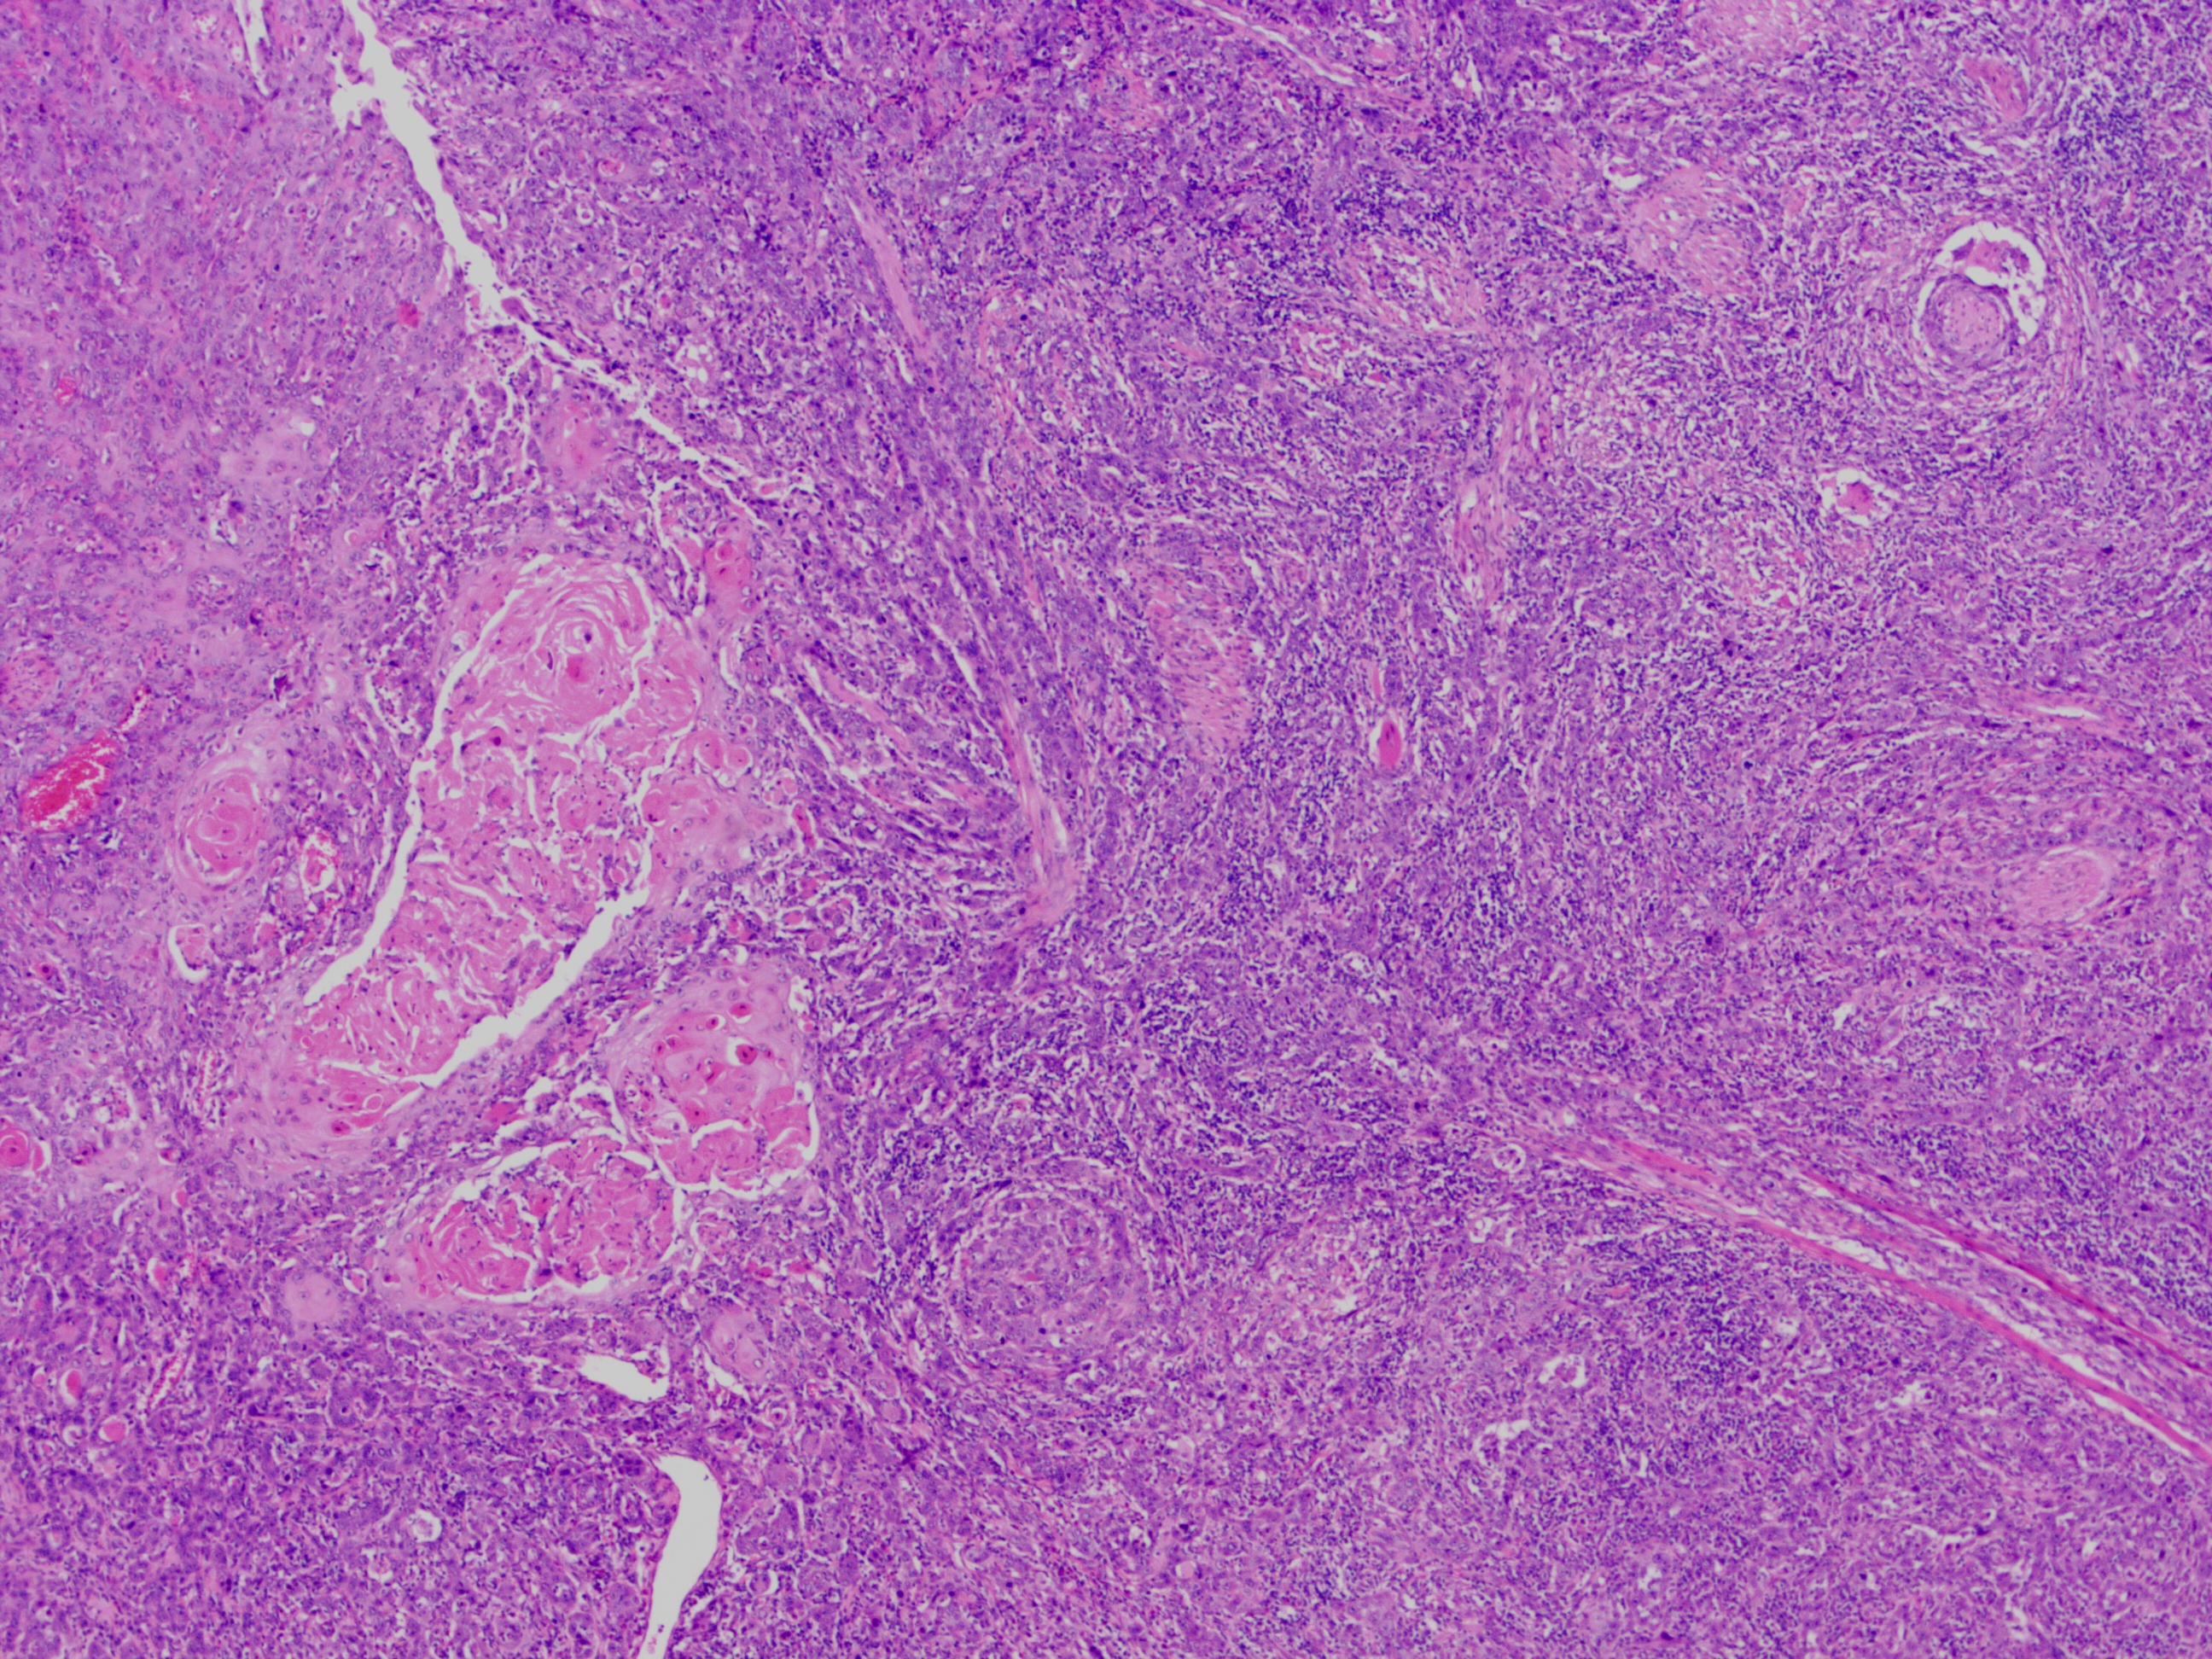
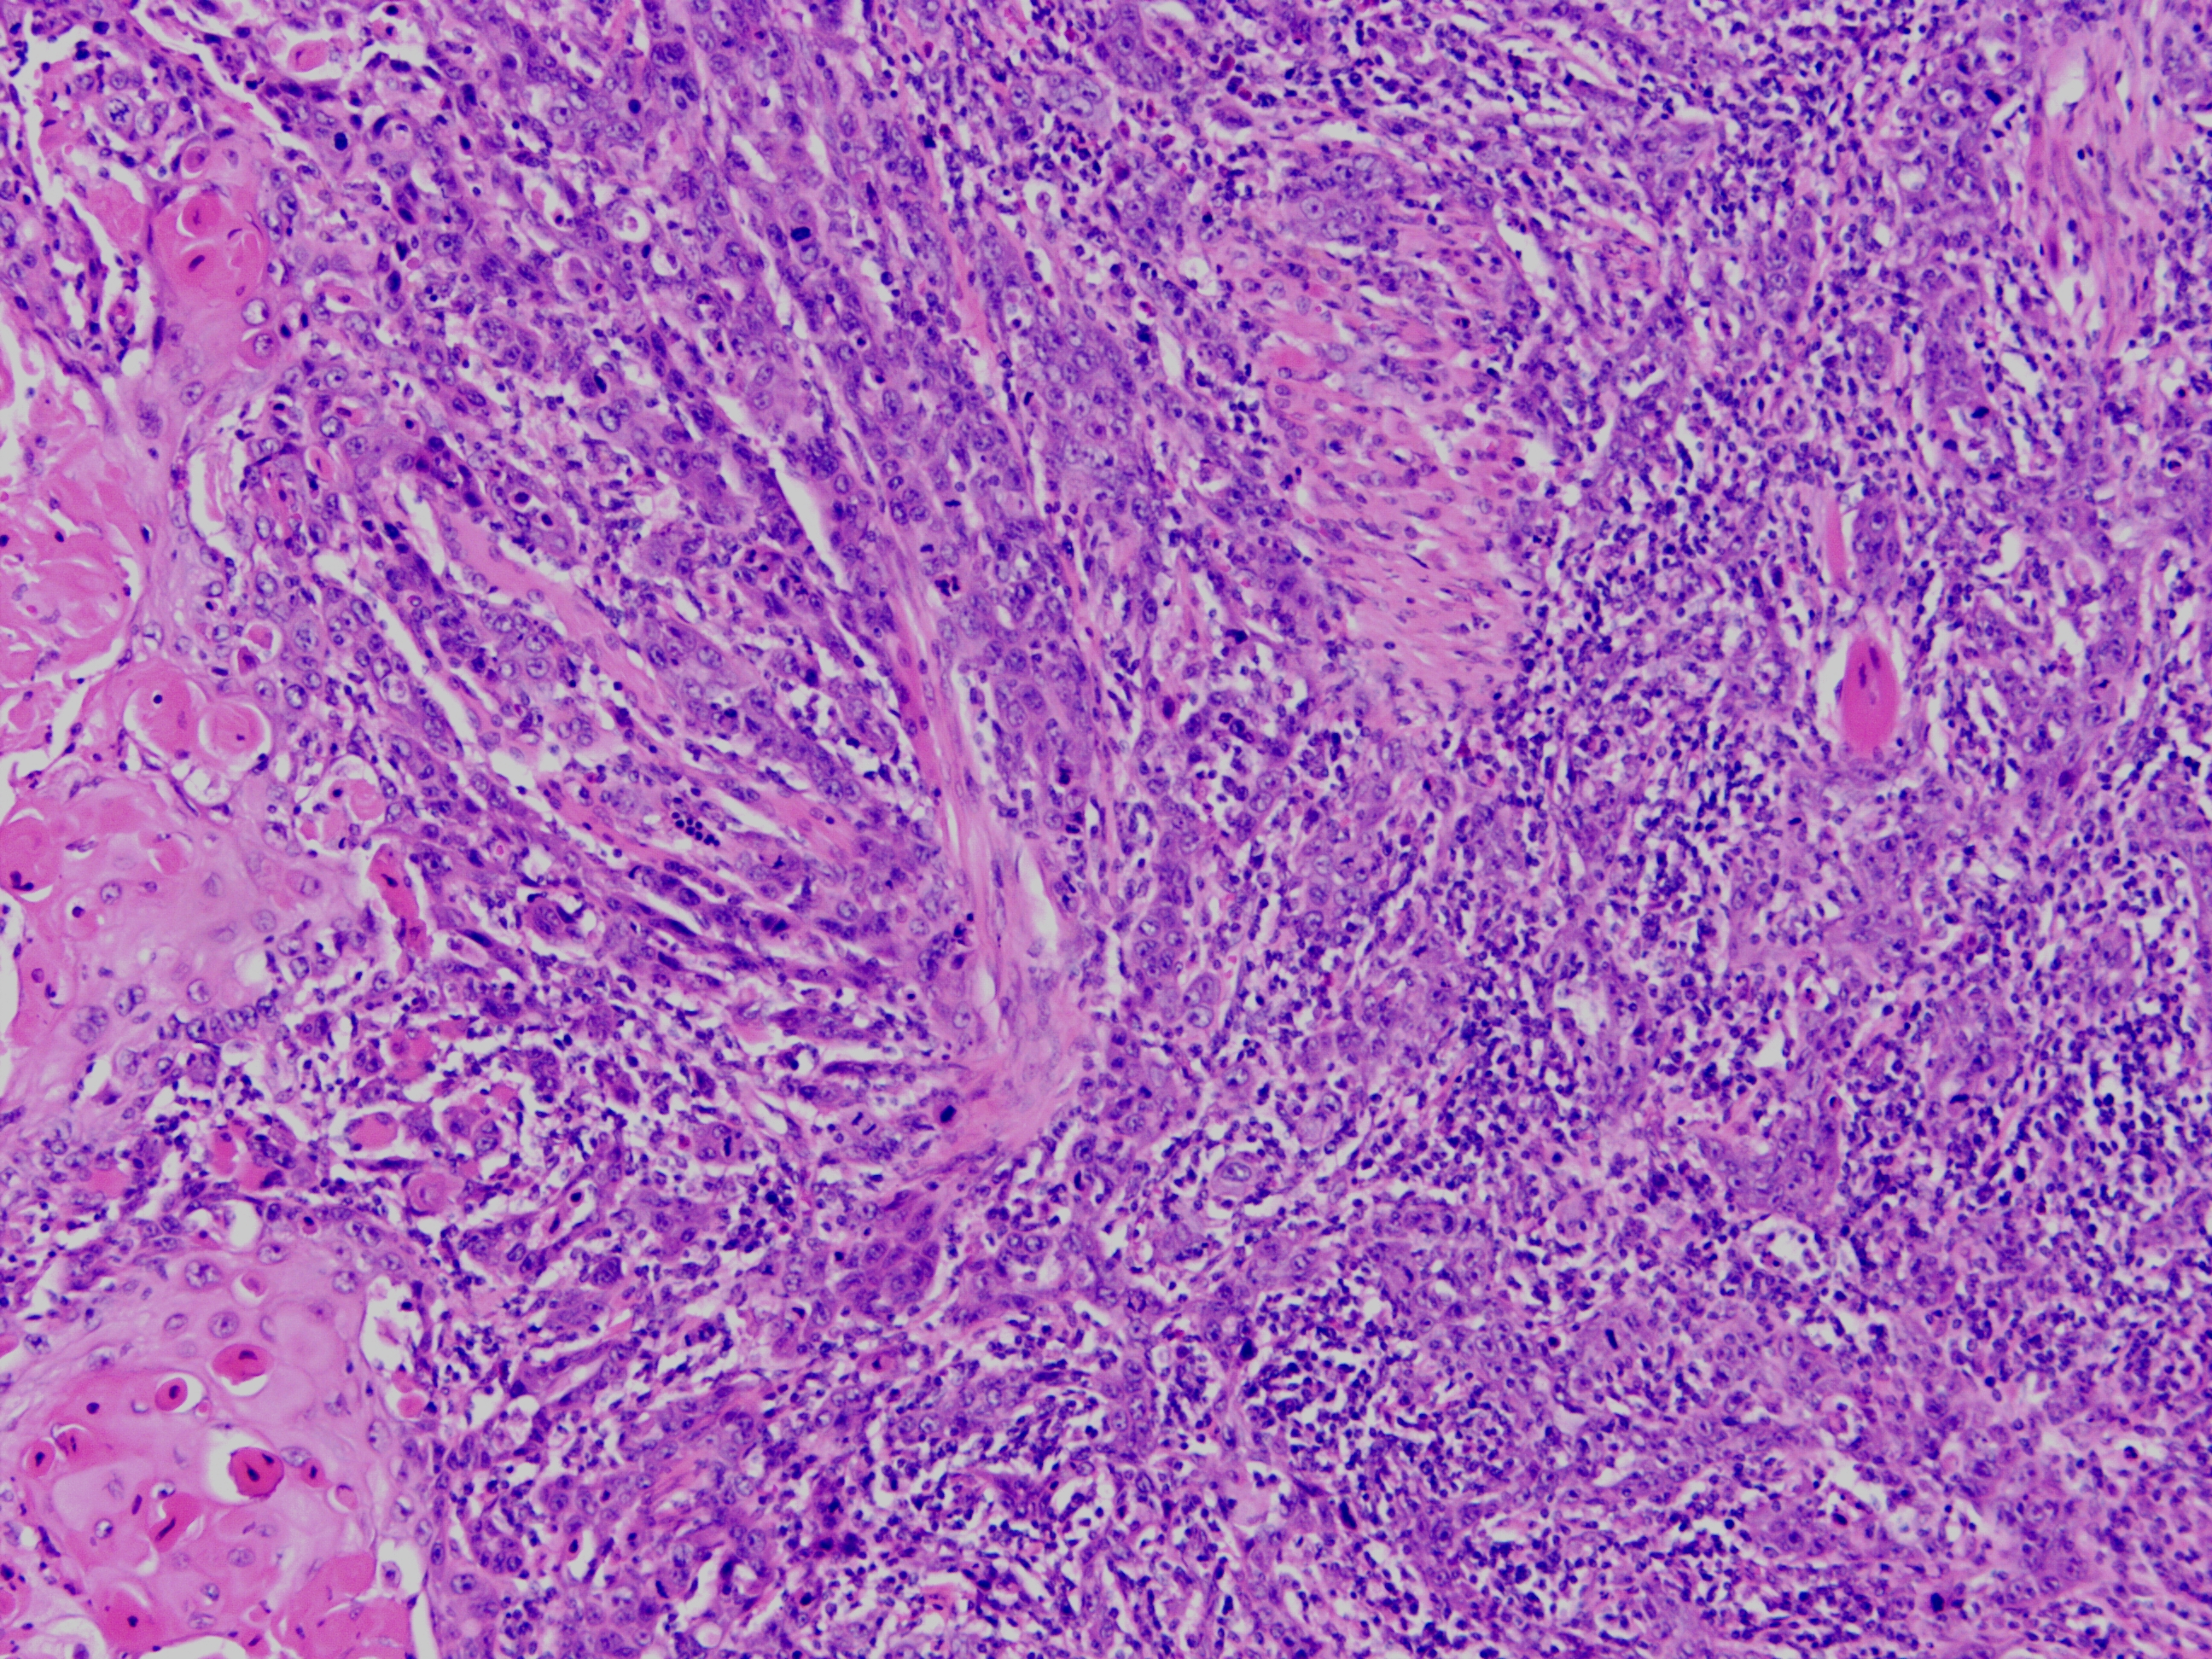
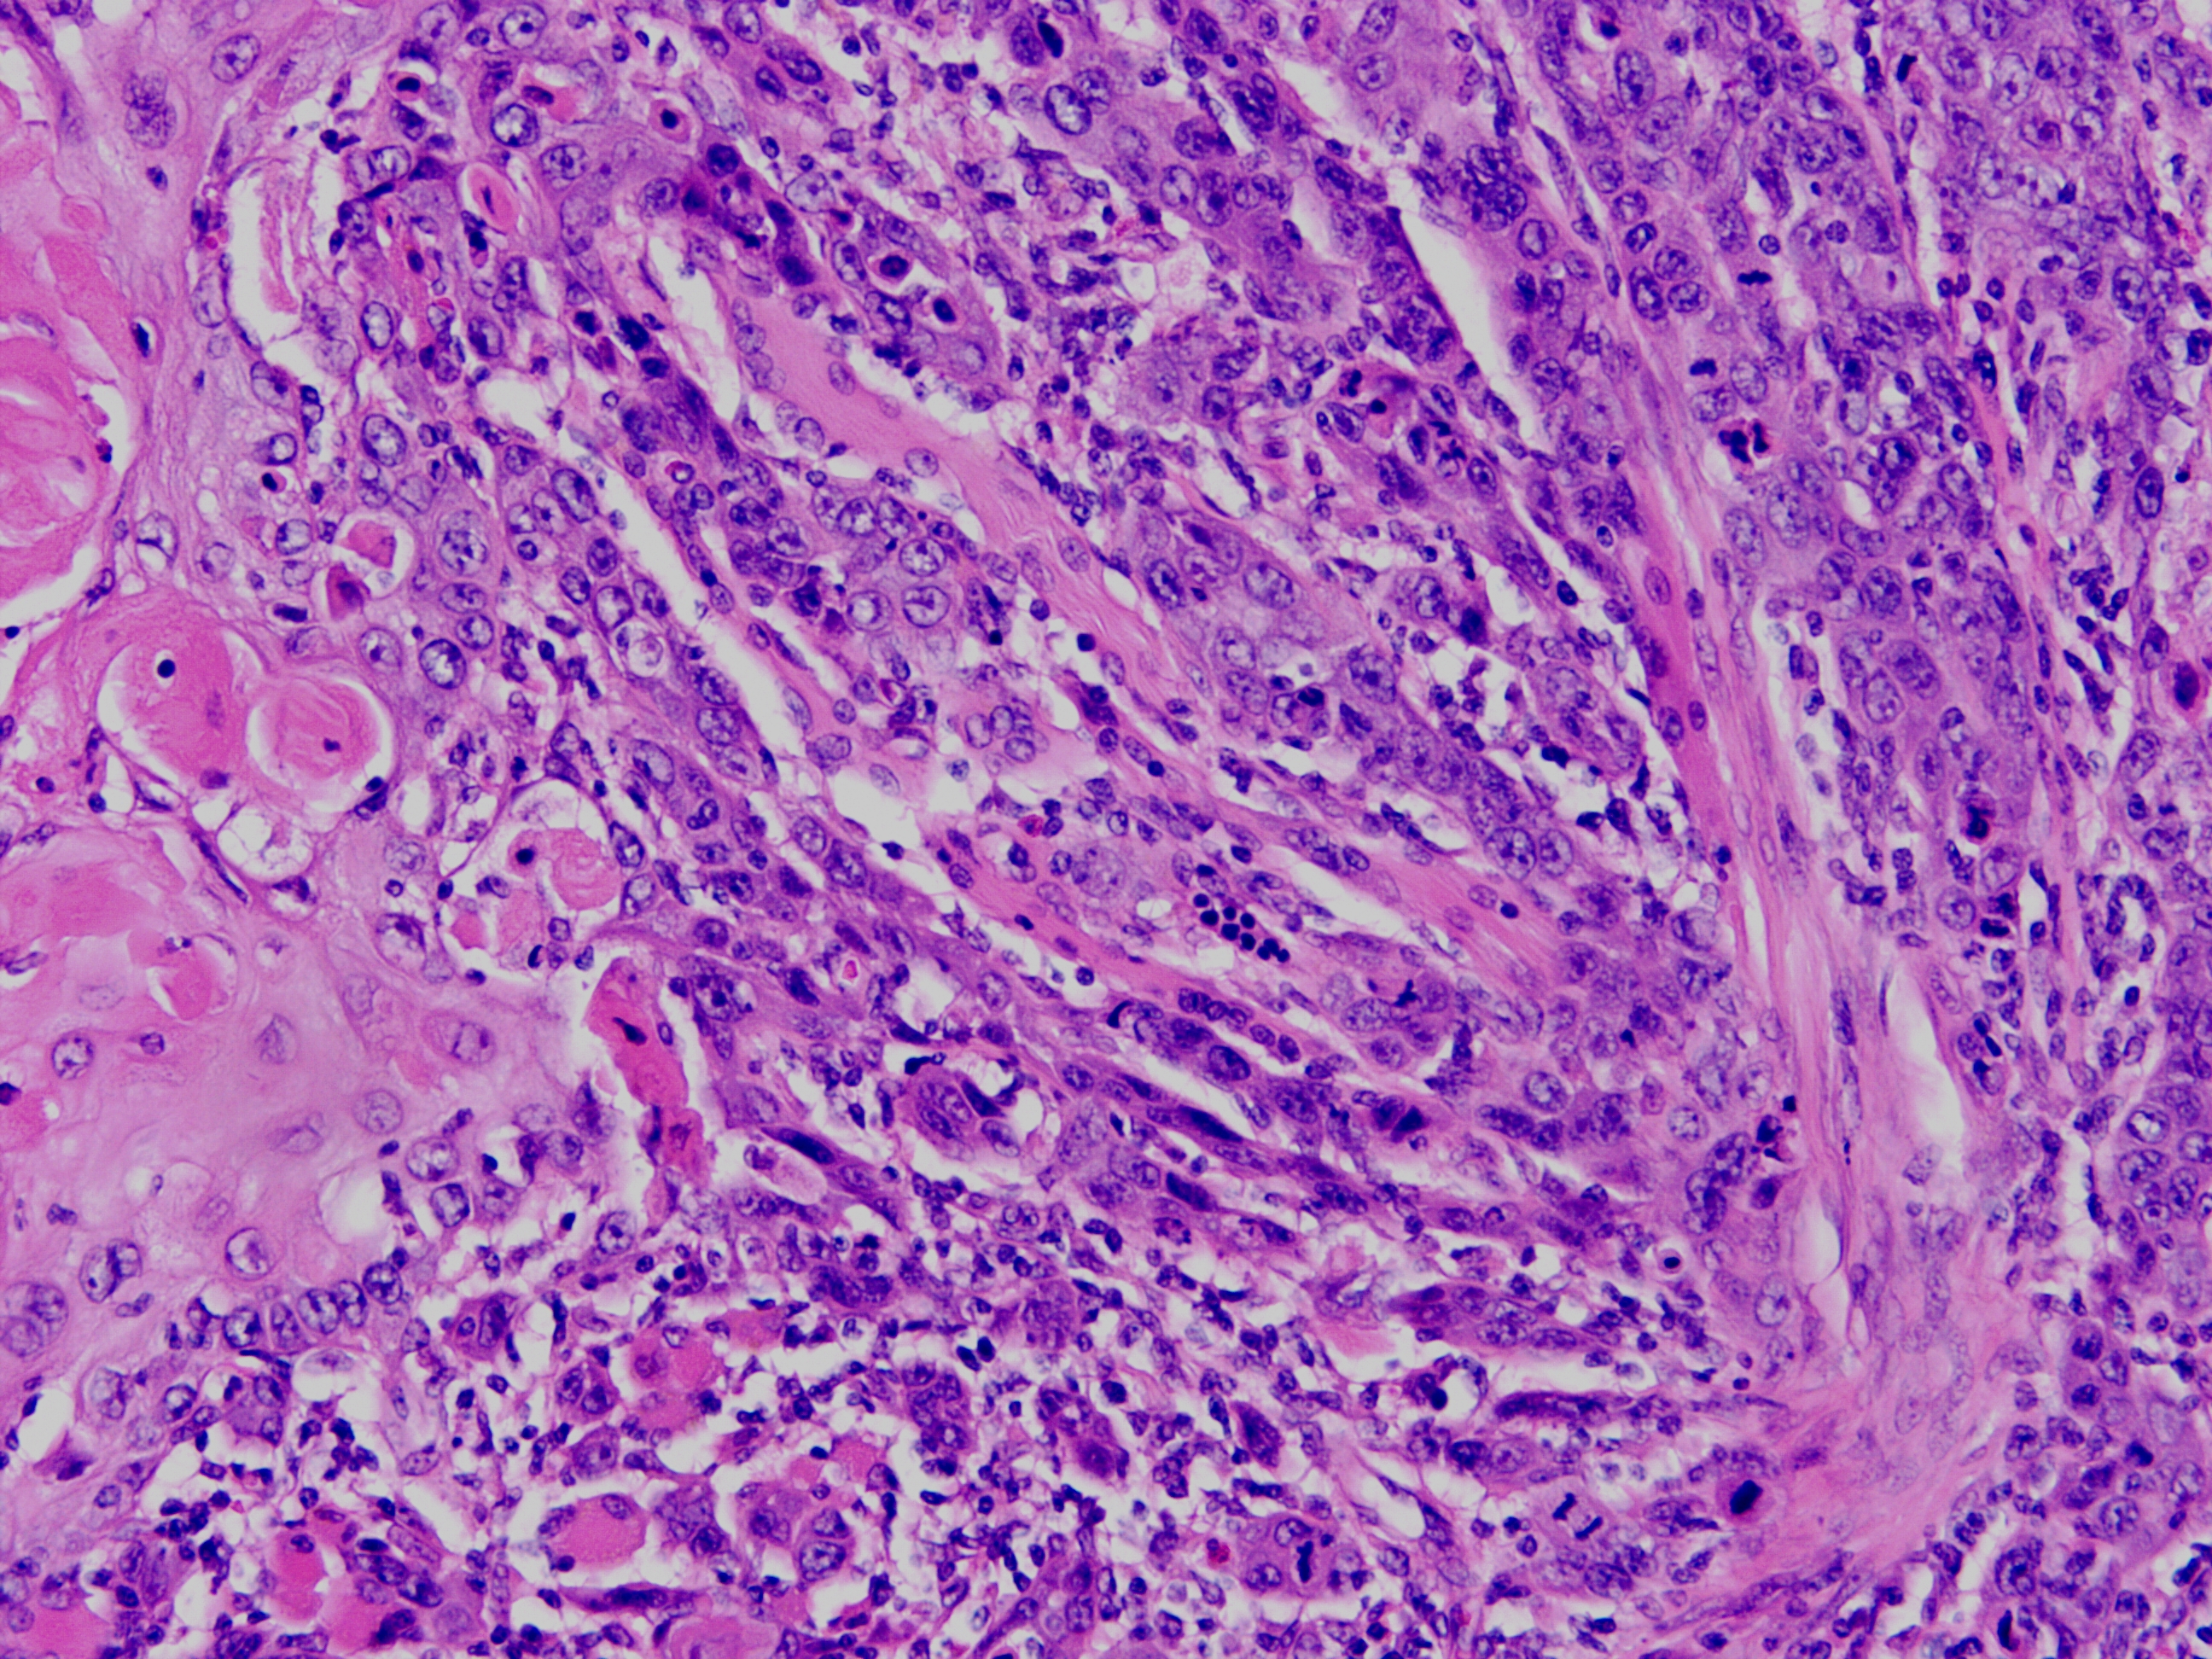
Histology of a lesion of the tongue (H&E). The pathologist photographed the tumor core at original magnifications of x40, x100 and x200, in that order.
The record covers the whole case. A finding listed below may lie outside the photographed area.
The diagnosis is moderately differentiated squamous cell carcinoma of the tongue. Recorded findings include perineural invasion and lymph node metastasis. No evidence of vascular invasion is recorded. The record gives the surgical margin as clear of tumor.